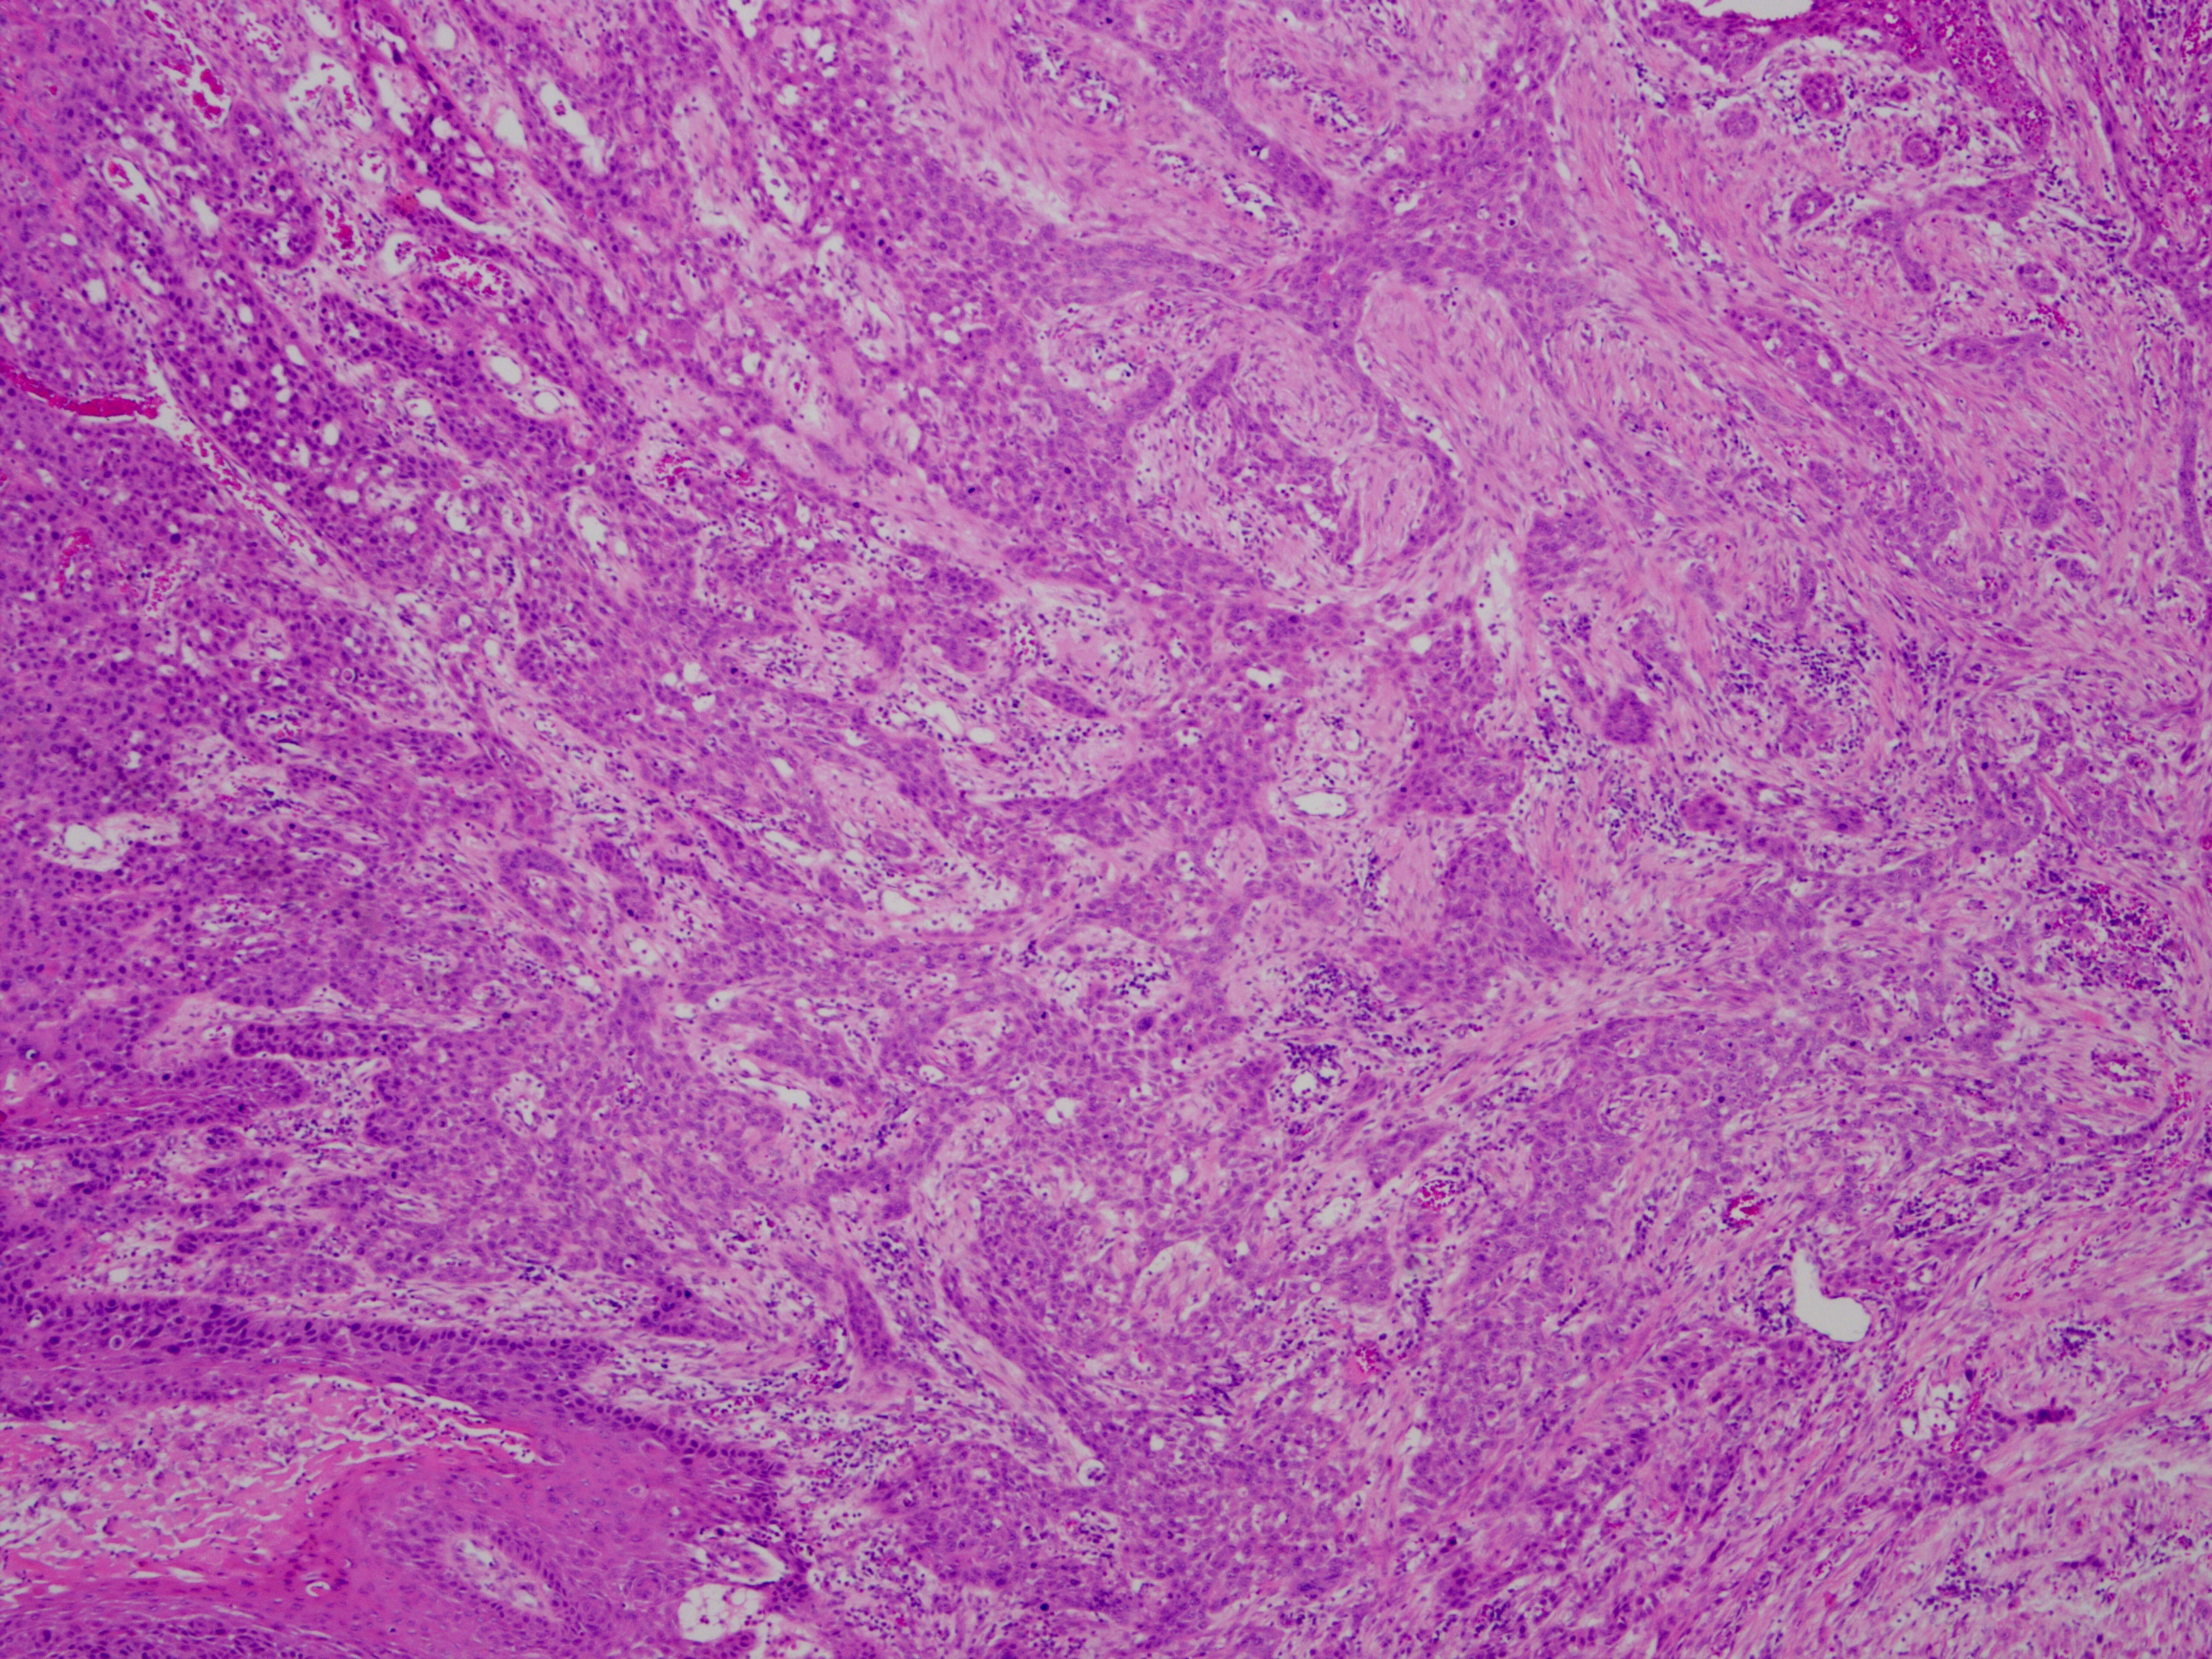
Above: 4× objective.
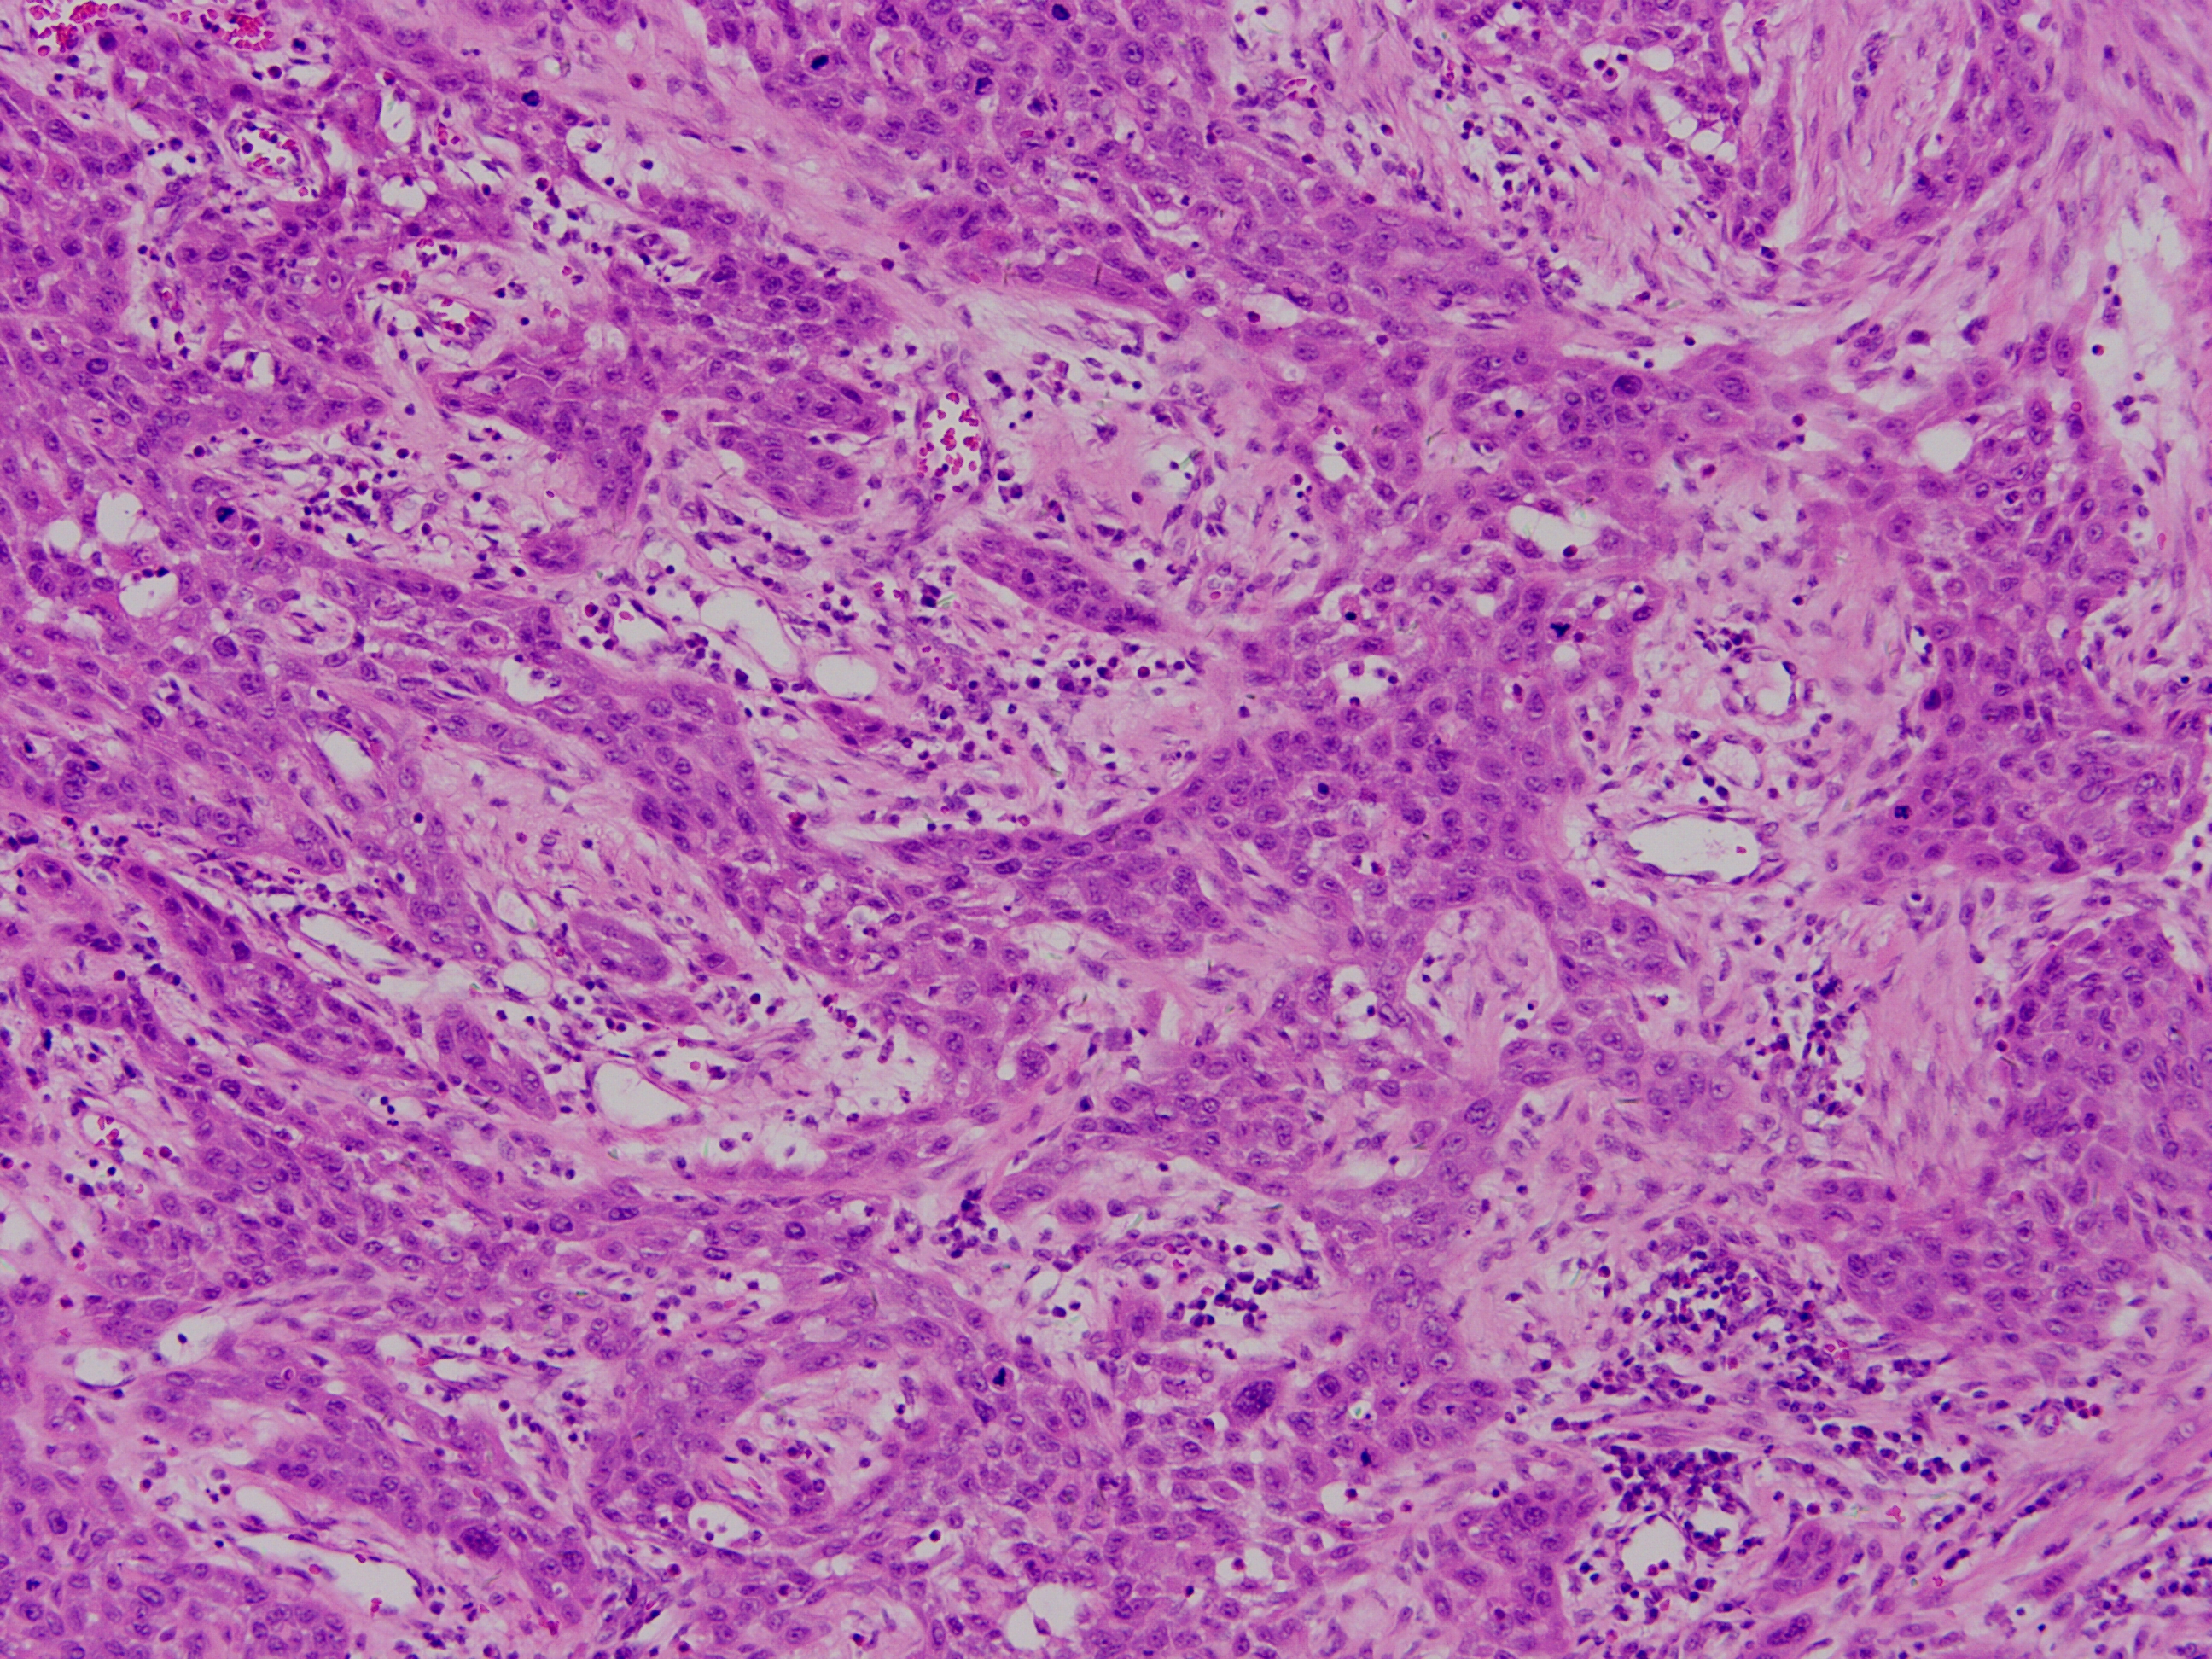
Above: 10× objective.
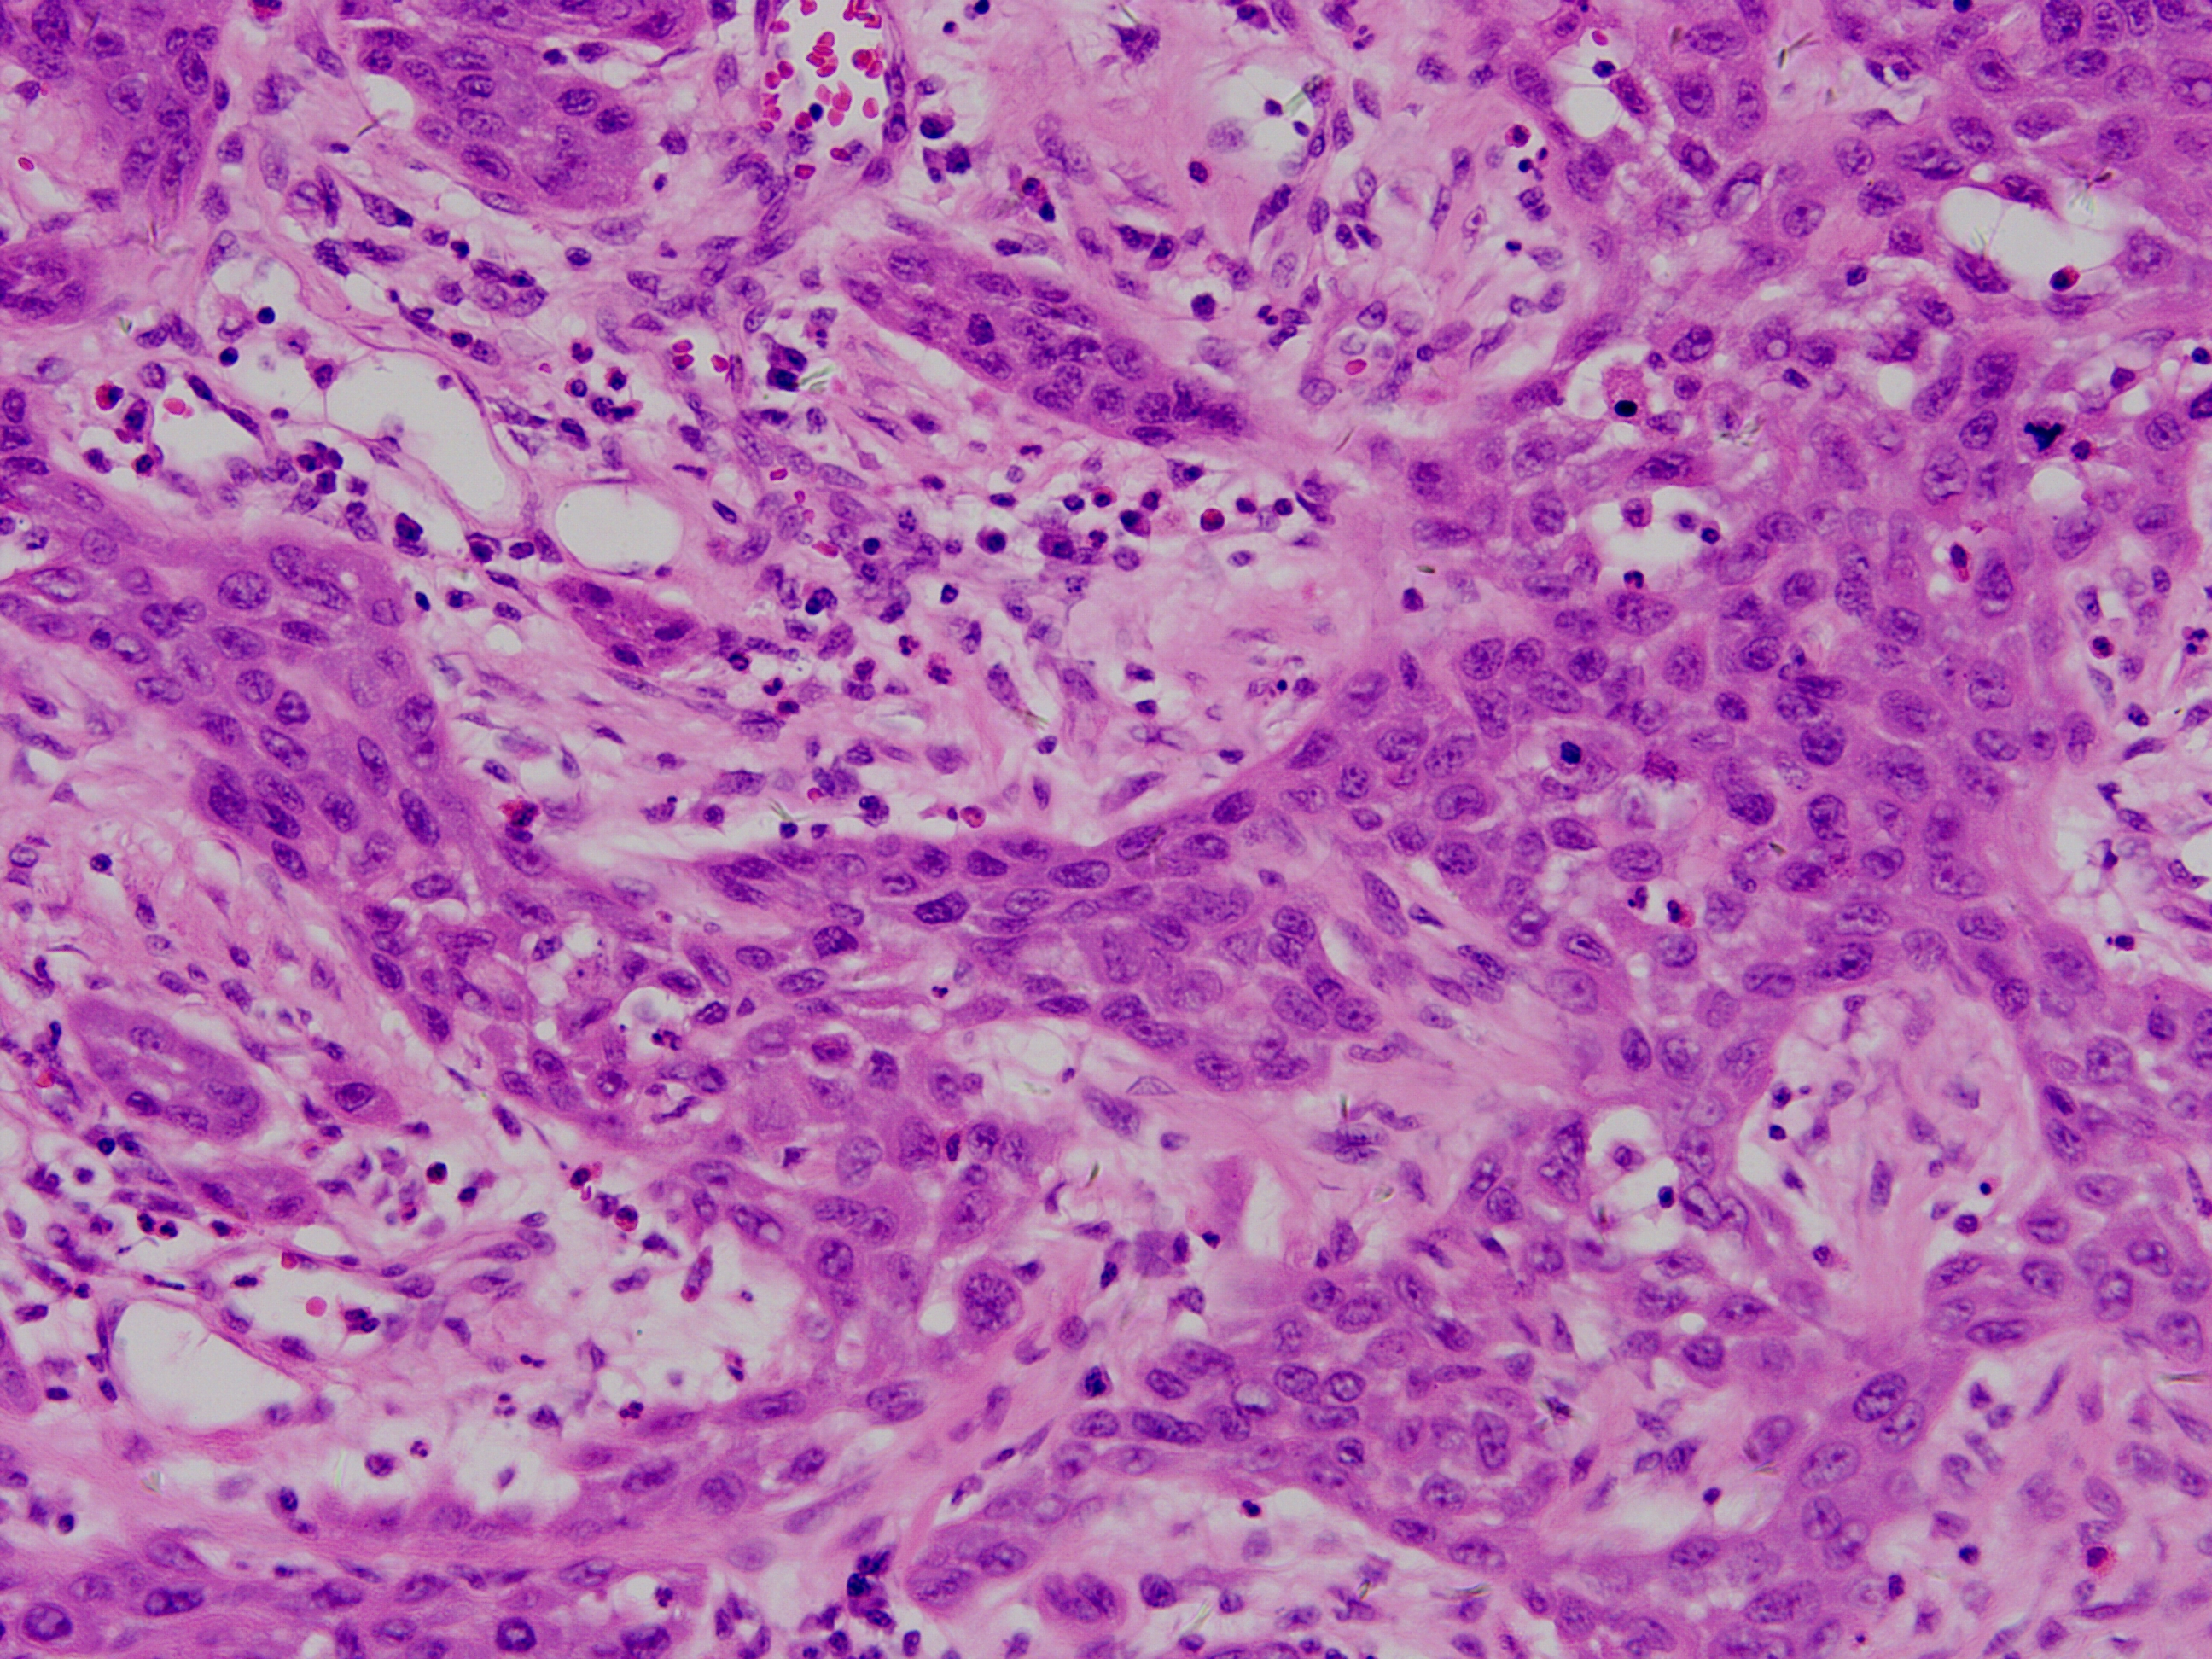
Above: 20× objective.
Hematoxylin and eosin section from the tongue, with the core of the tumor photographed through the microscope.
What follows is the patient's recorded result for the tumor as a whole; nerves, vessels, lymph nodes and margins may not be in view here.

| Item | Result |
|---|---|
| Diagnosis | squamous cell carcinoma |
| Differentiation | poorly differentiated |
| Vascular invasion | not recorded |
| Perineural invasion | recorded |
| Regional lymph node metastasis | not recorded |
| Resection margin | negative |